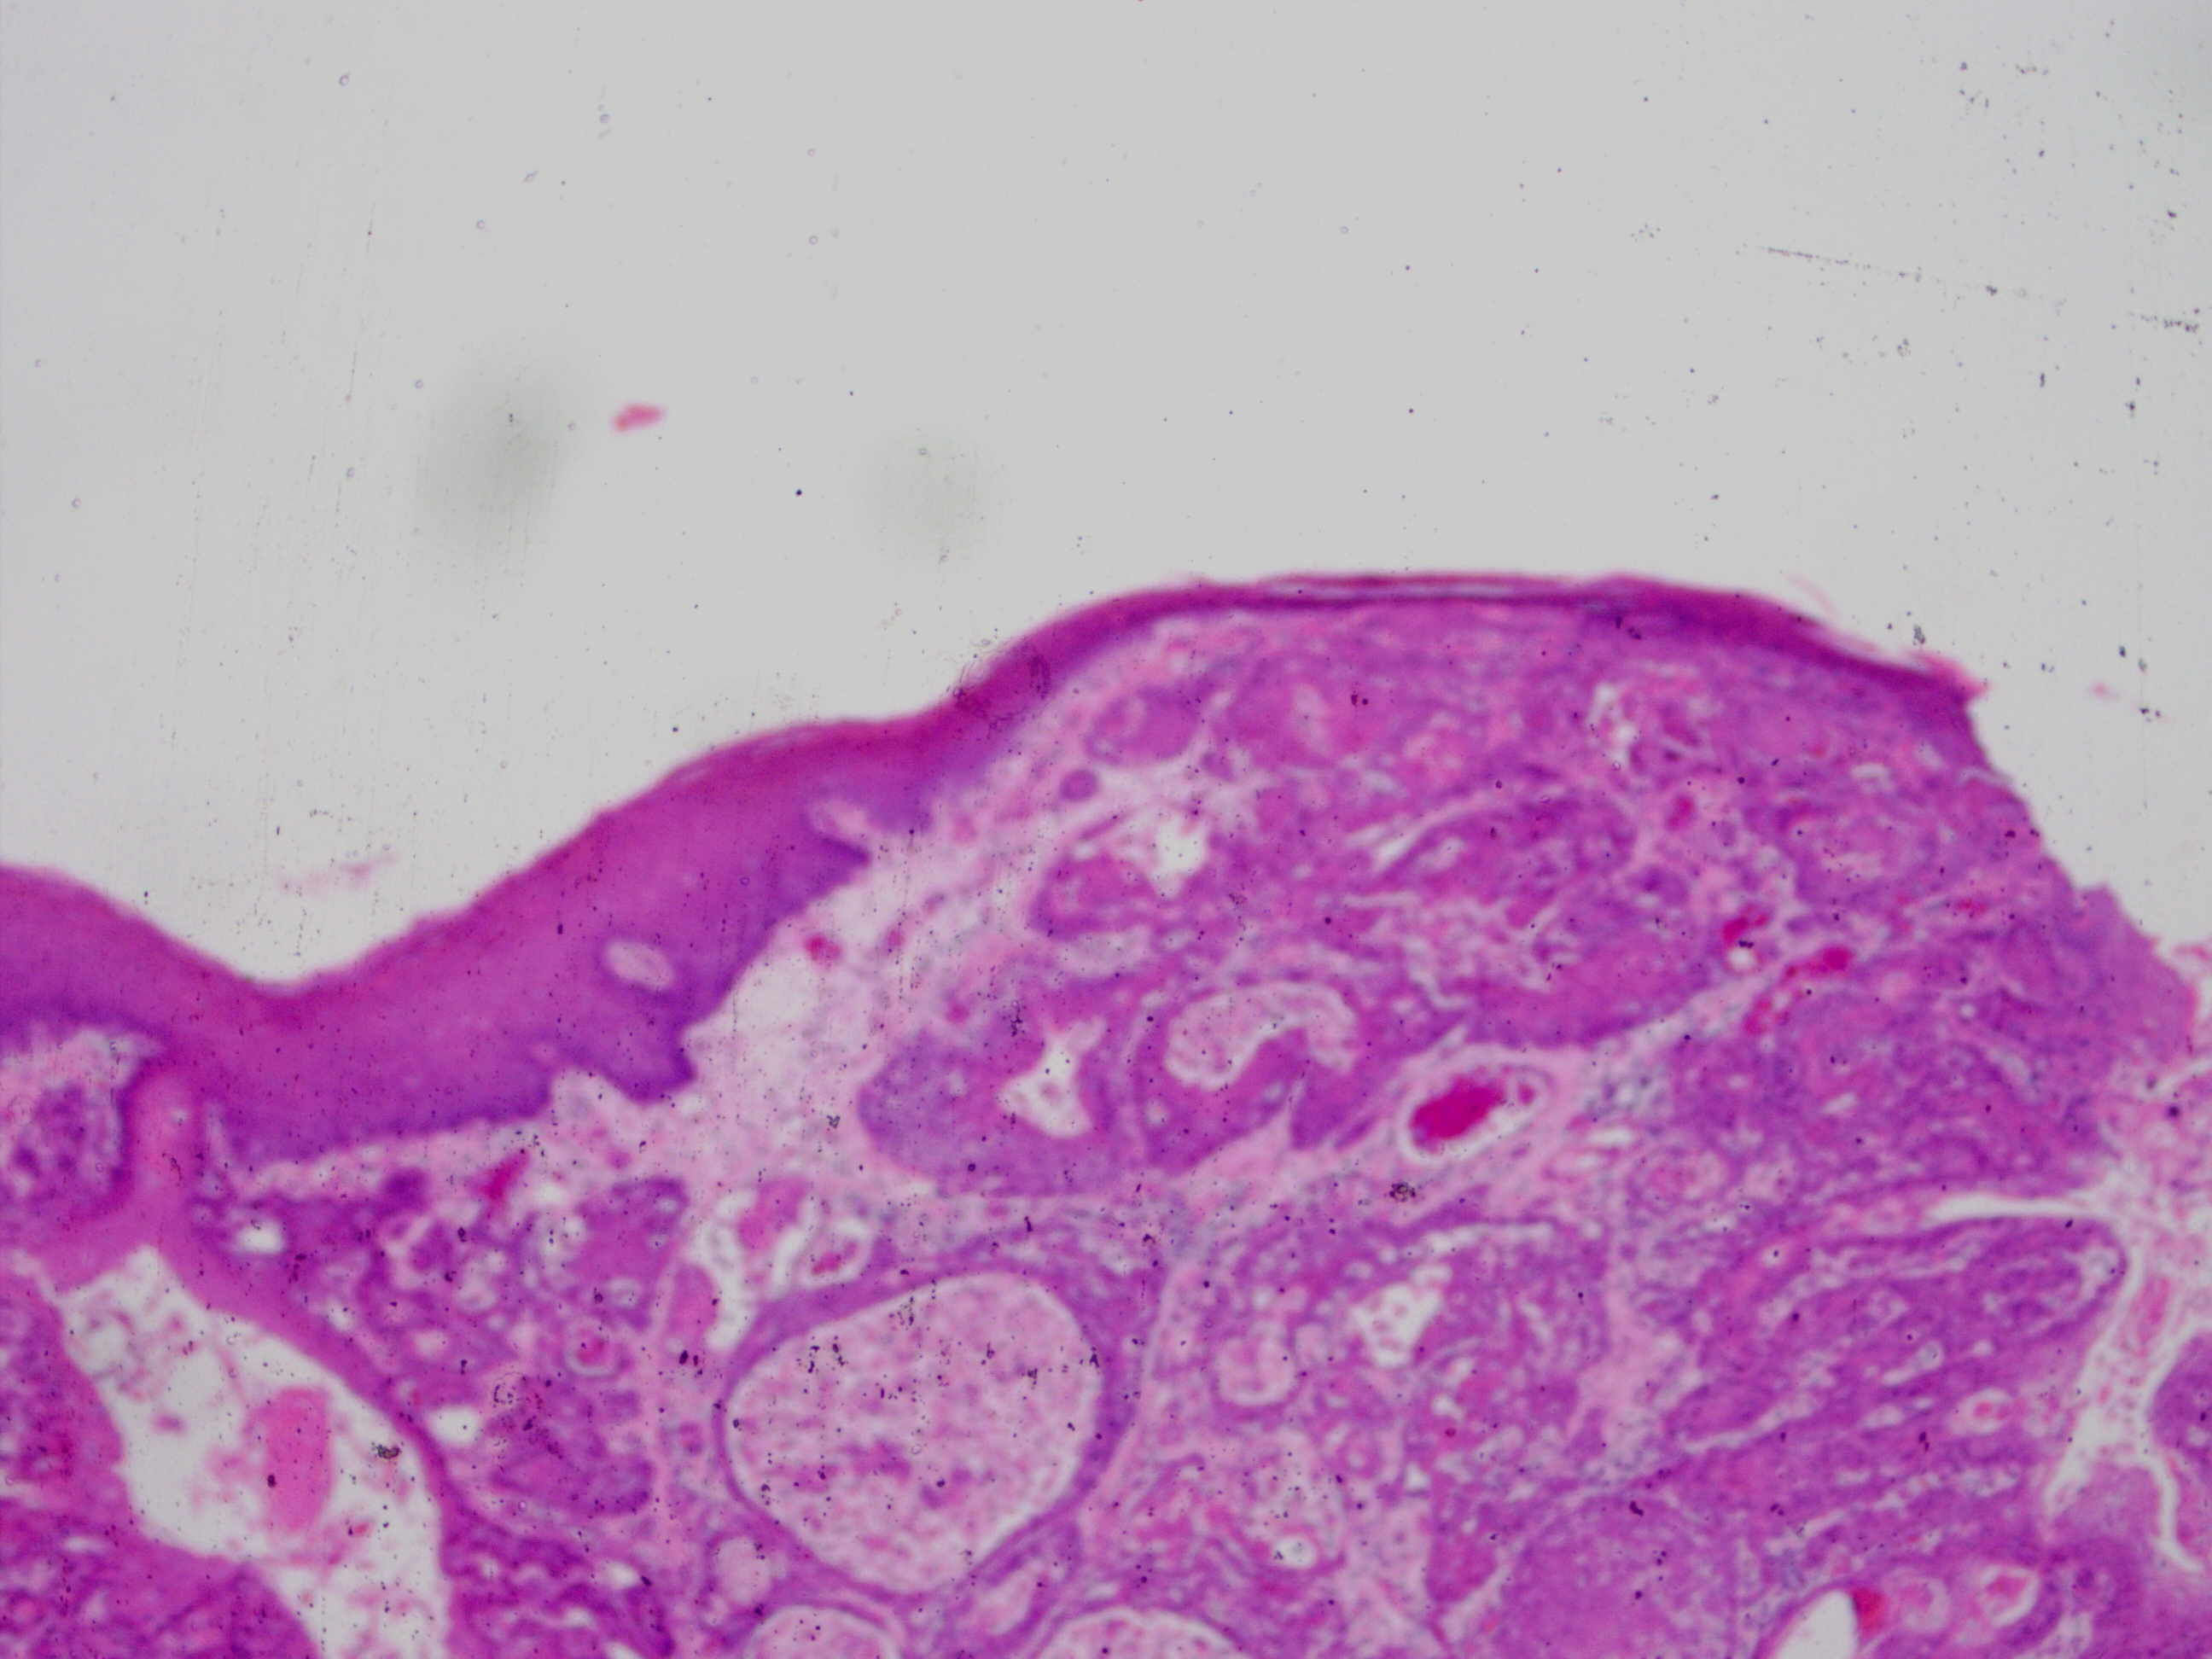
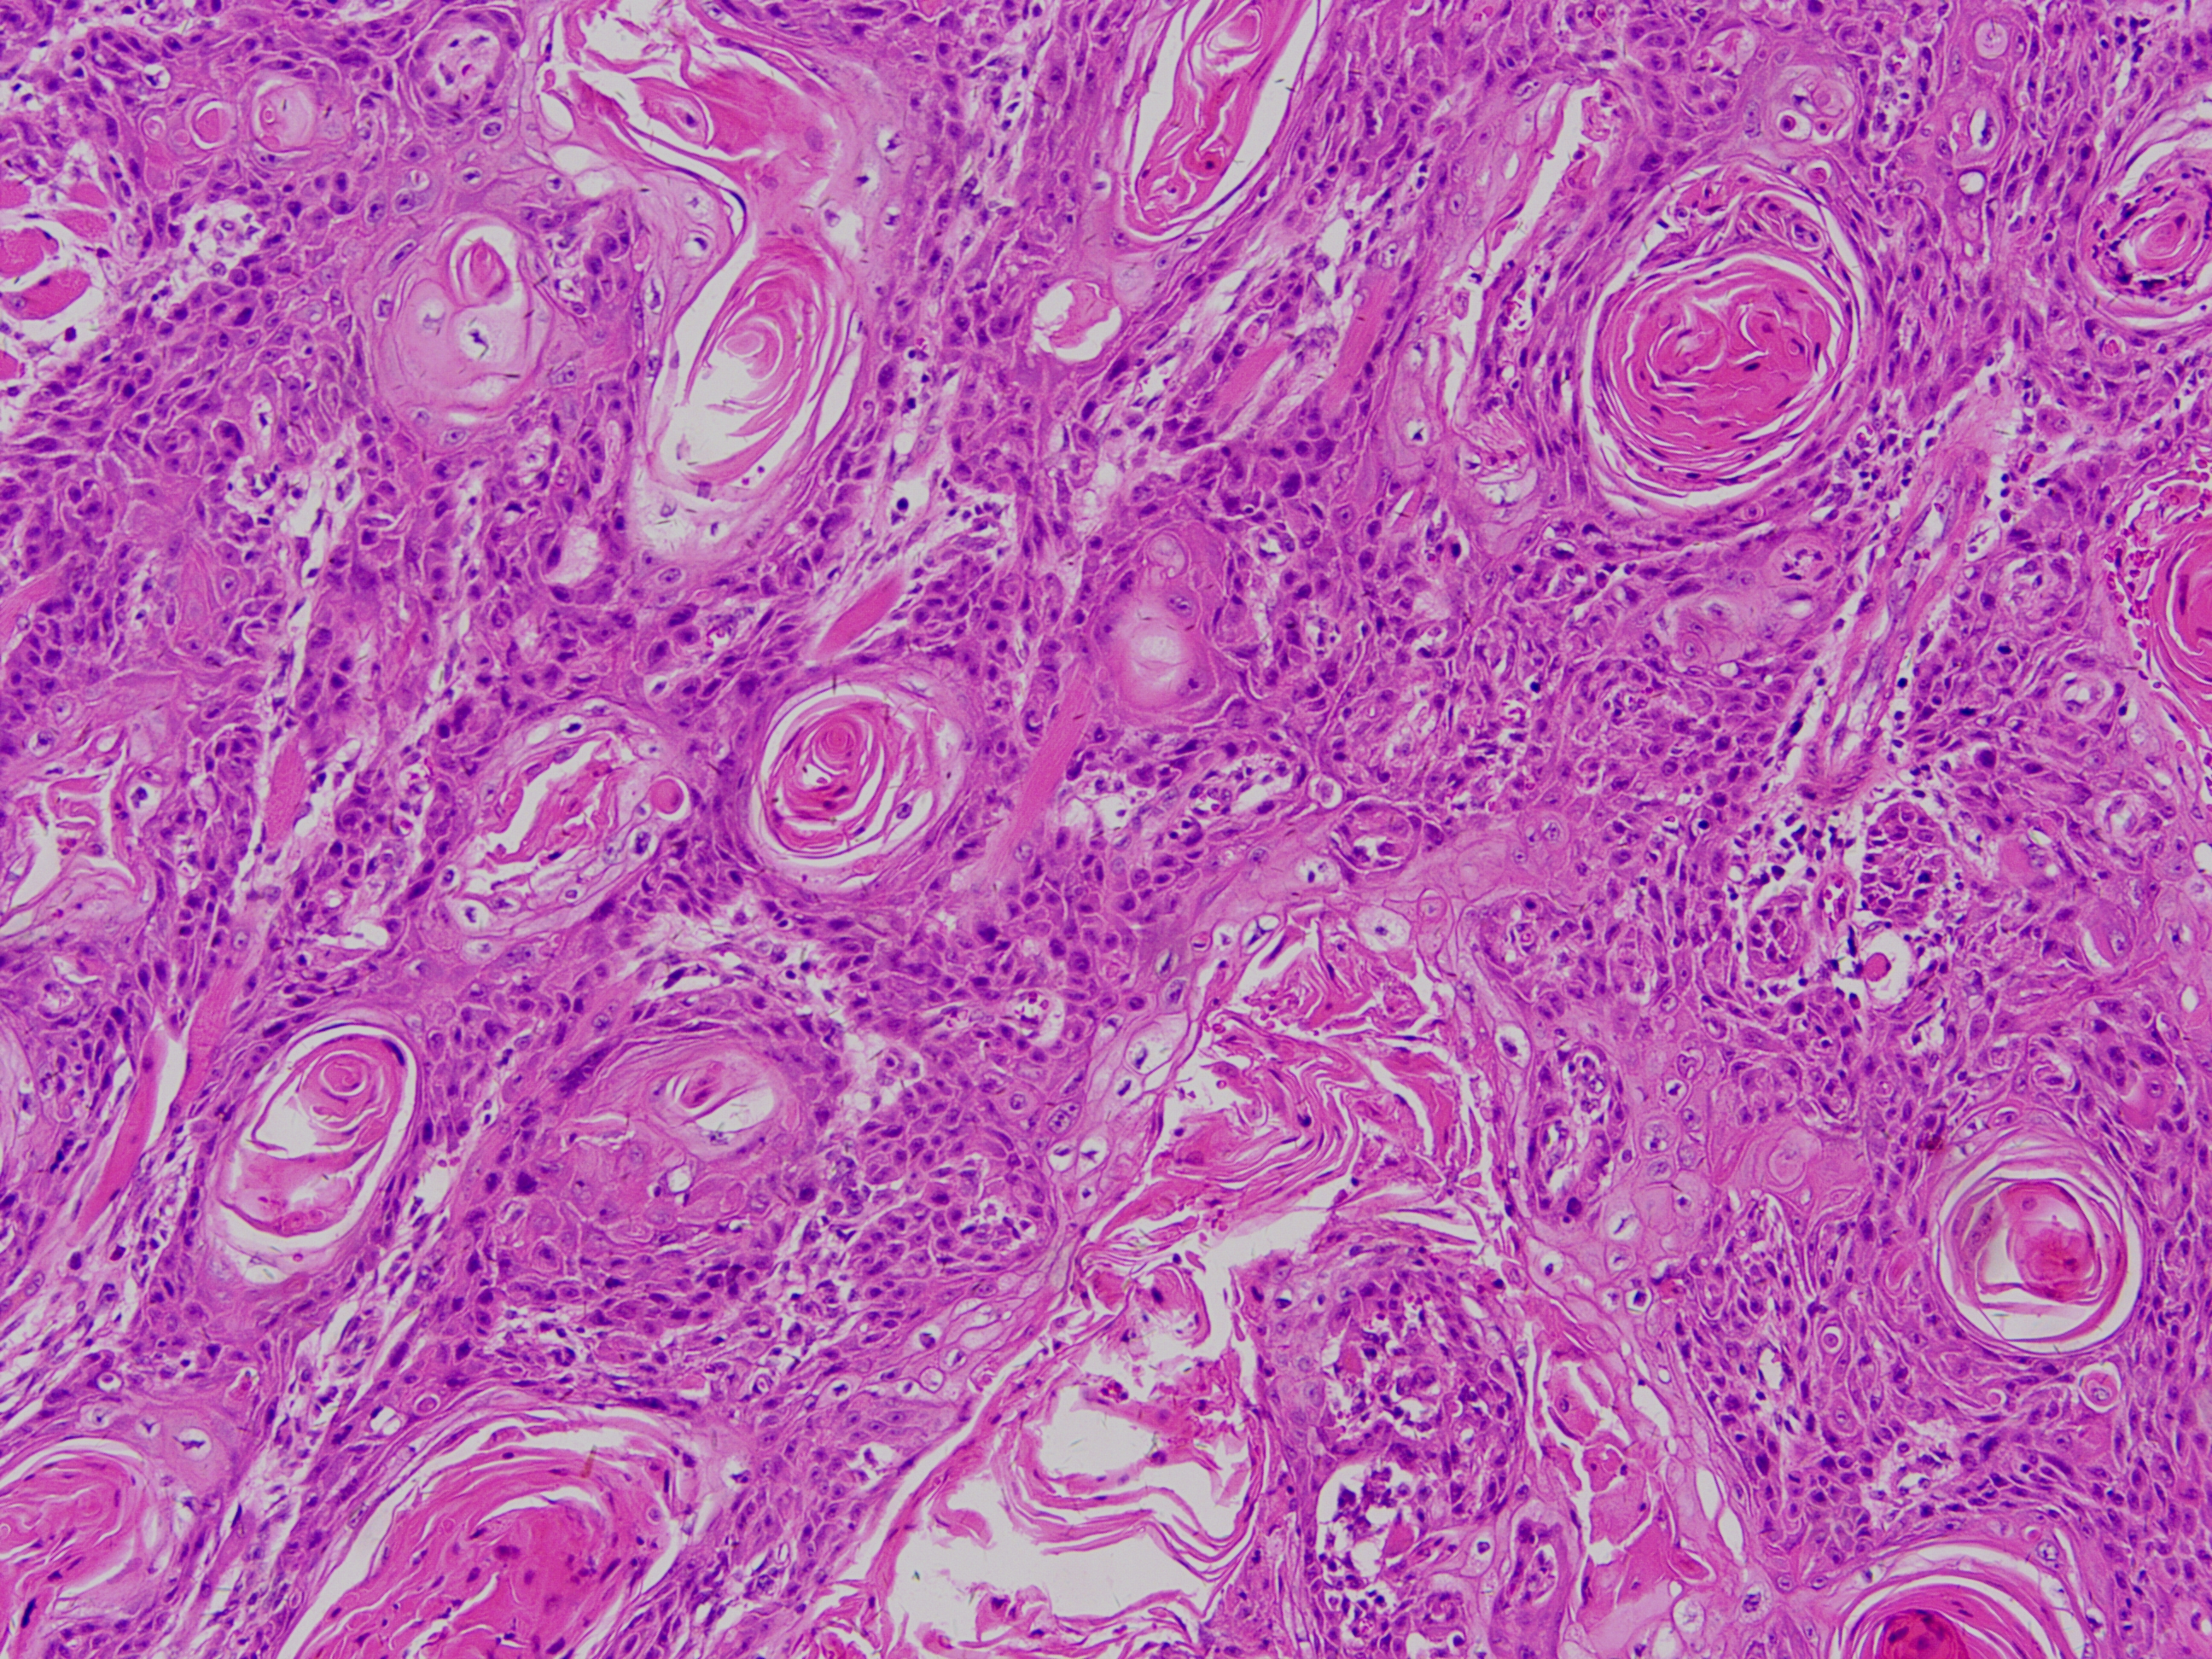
Image 2: H&E stain, total magnification 100×.
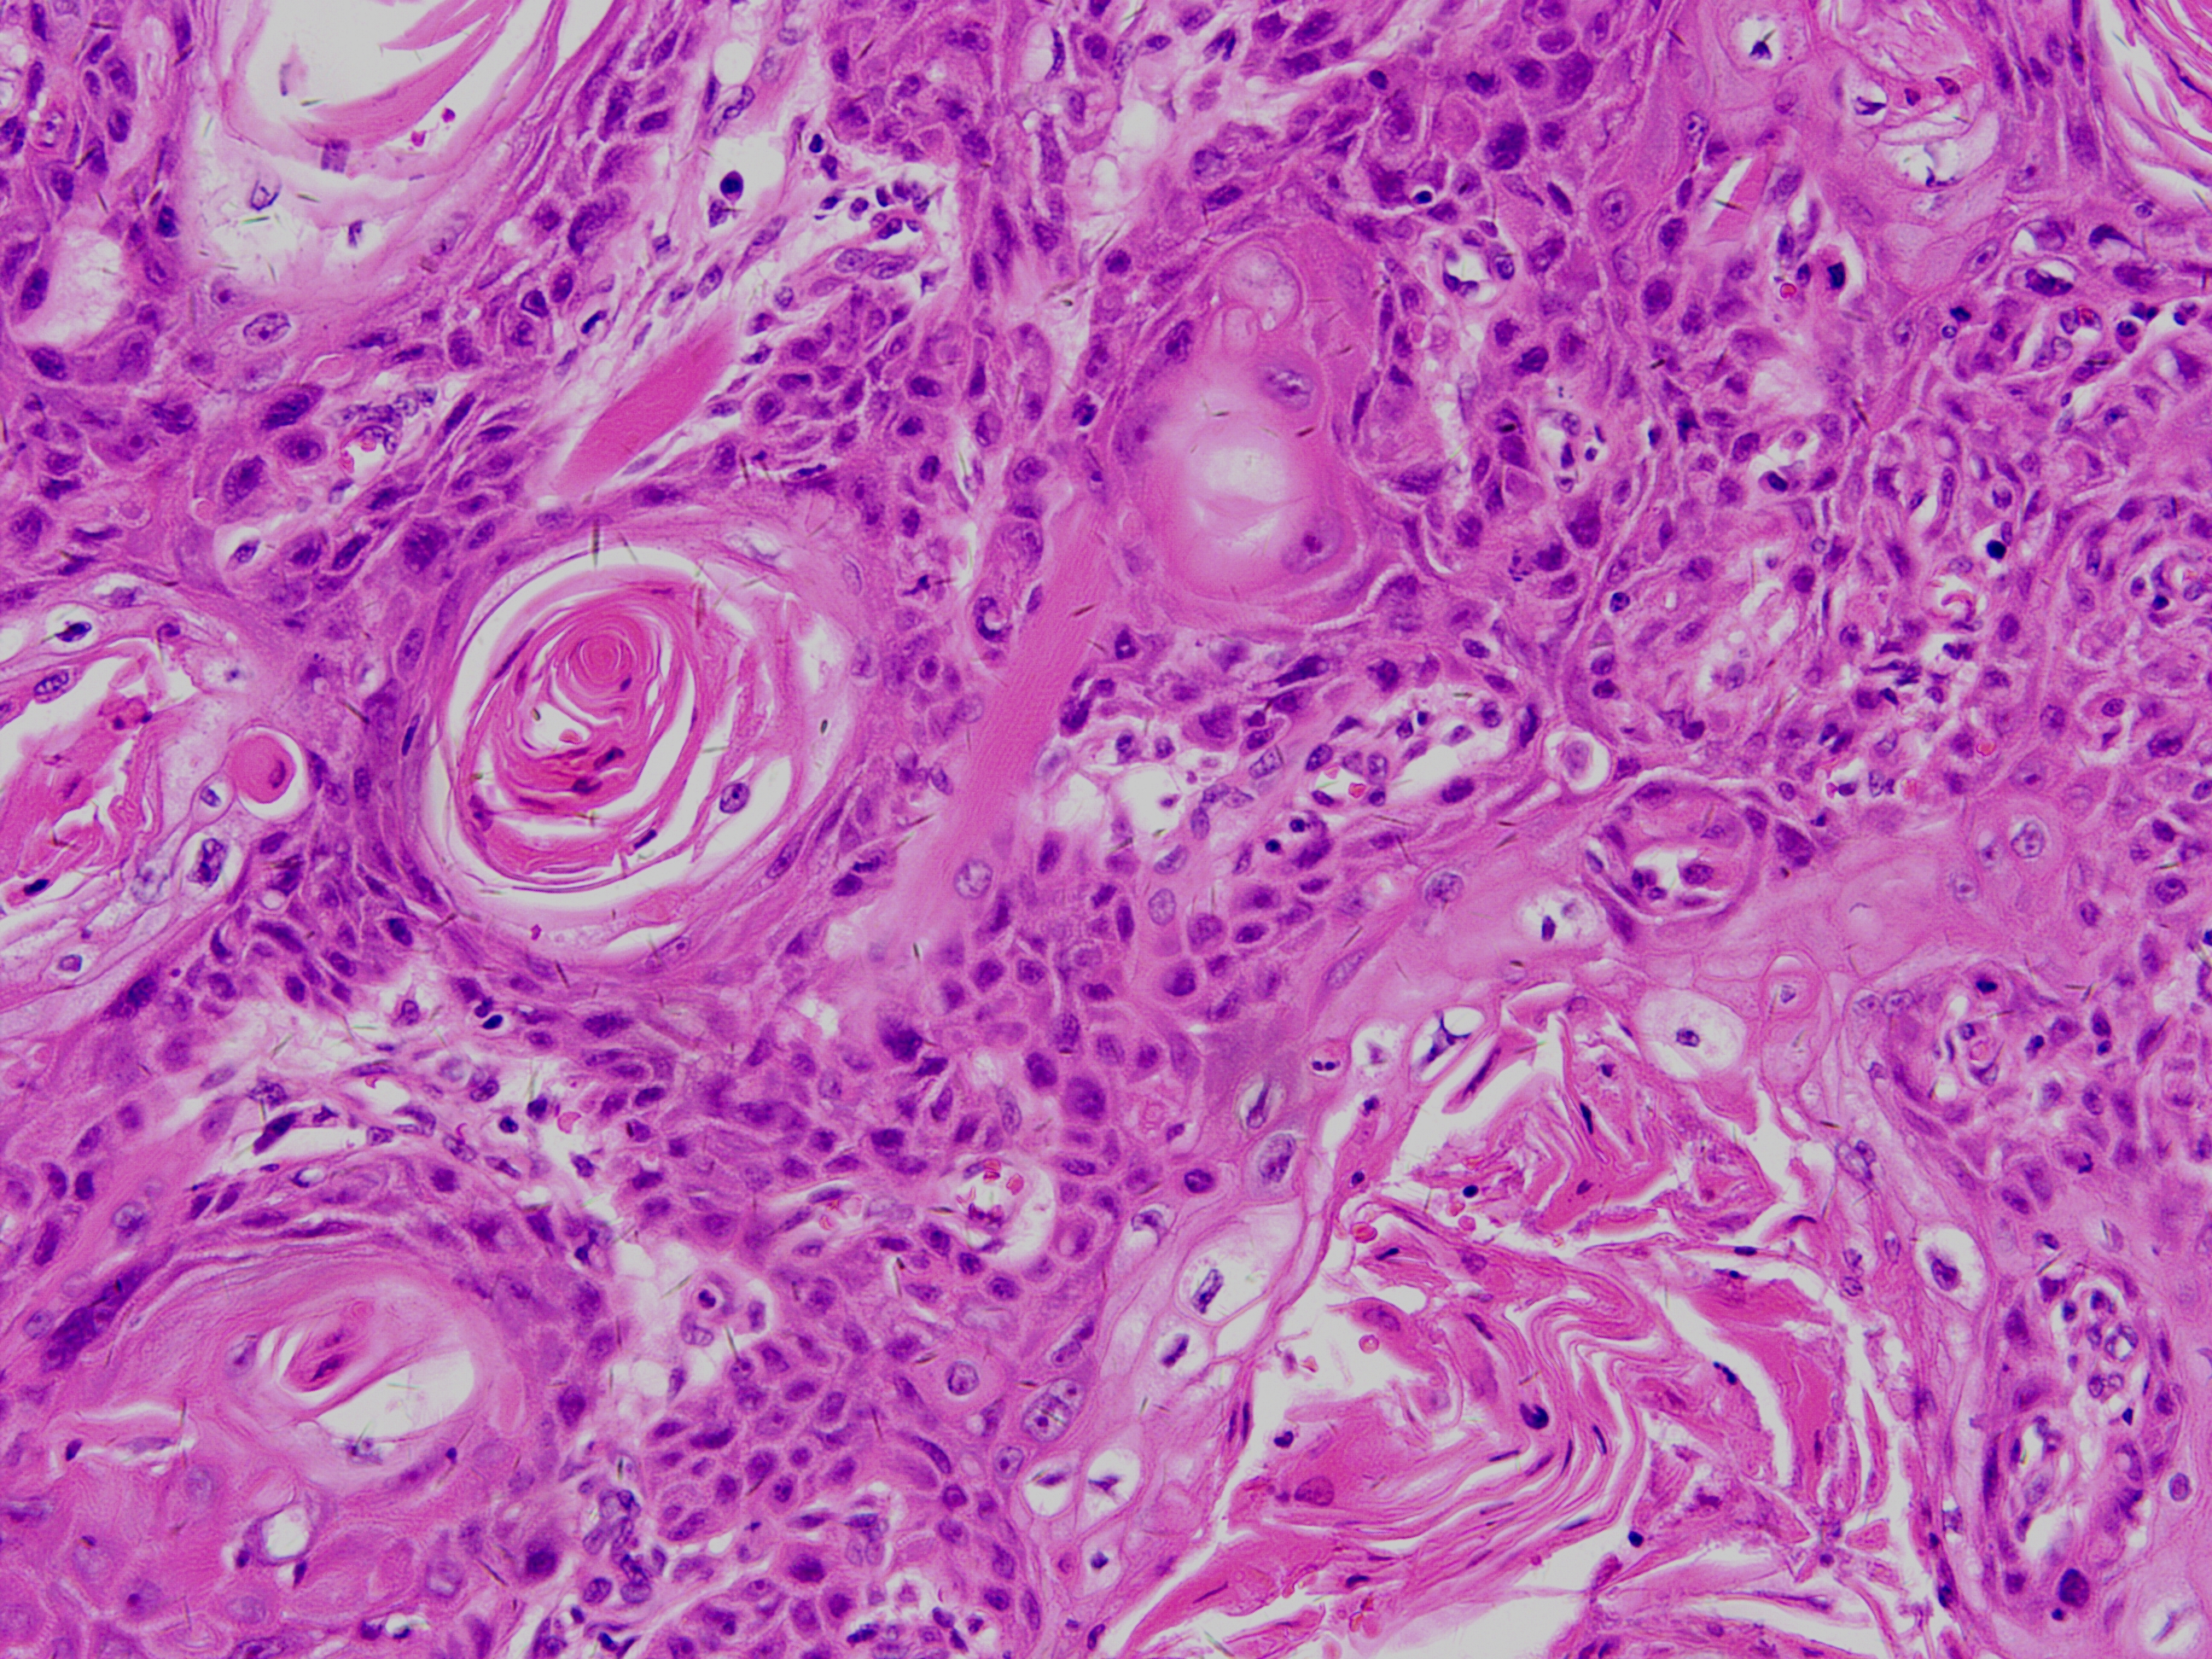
Image 3: H&E stain, total magnification 200×.
Hematoxylin and eosin section from the tongue, with the lesion photographed through the microscope.
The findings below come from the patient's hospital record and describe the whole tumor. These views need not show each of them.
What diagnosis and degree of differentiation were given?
Oral squamous cell carcinoma, well differentiated.
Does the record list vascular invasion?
Yes.
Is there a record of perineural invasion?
No, none was recorded.
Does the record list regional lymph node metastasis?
No.
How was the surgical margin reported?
Negative.